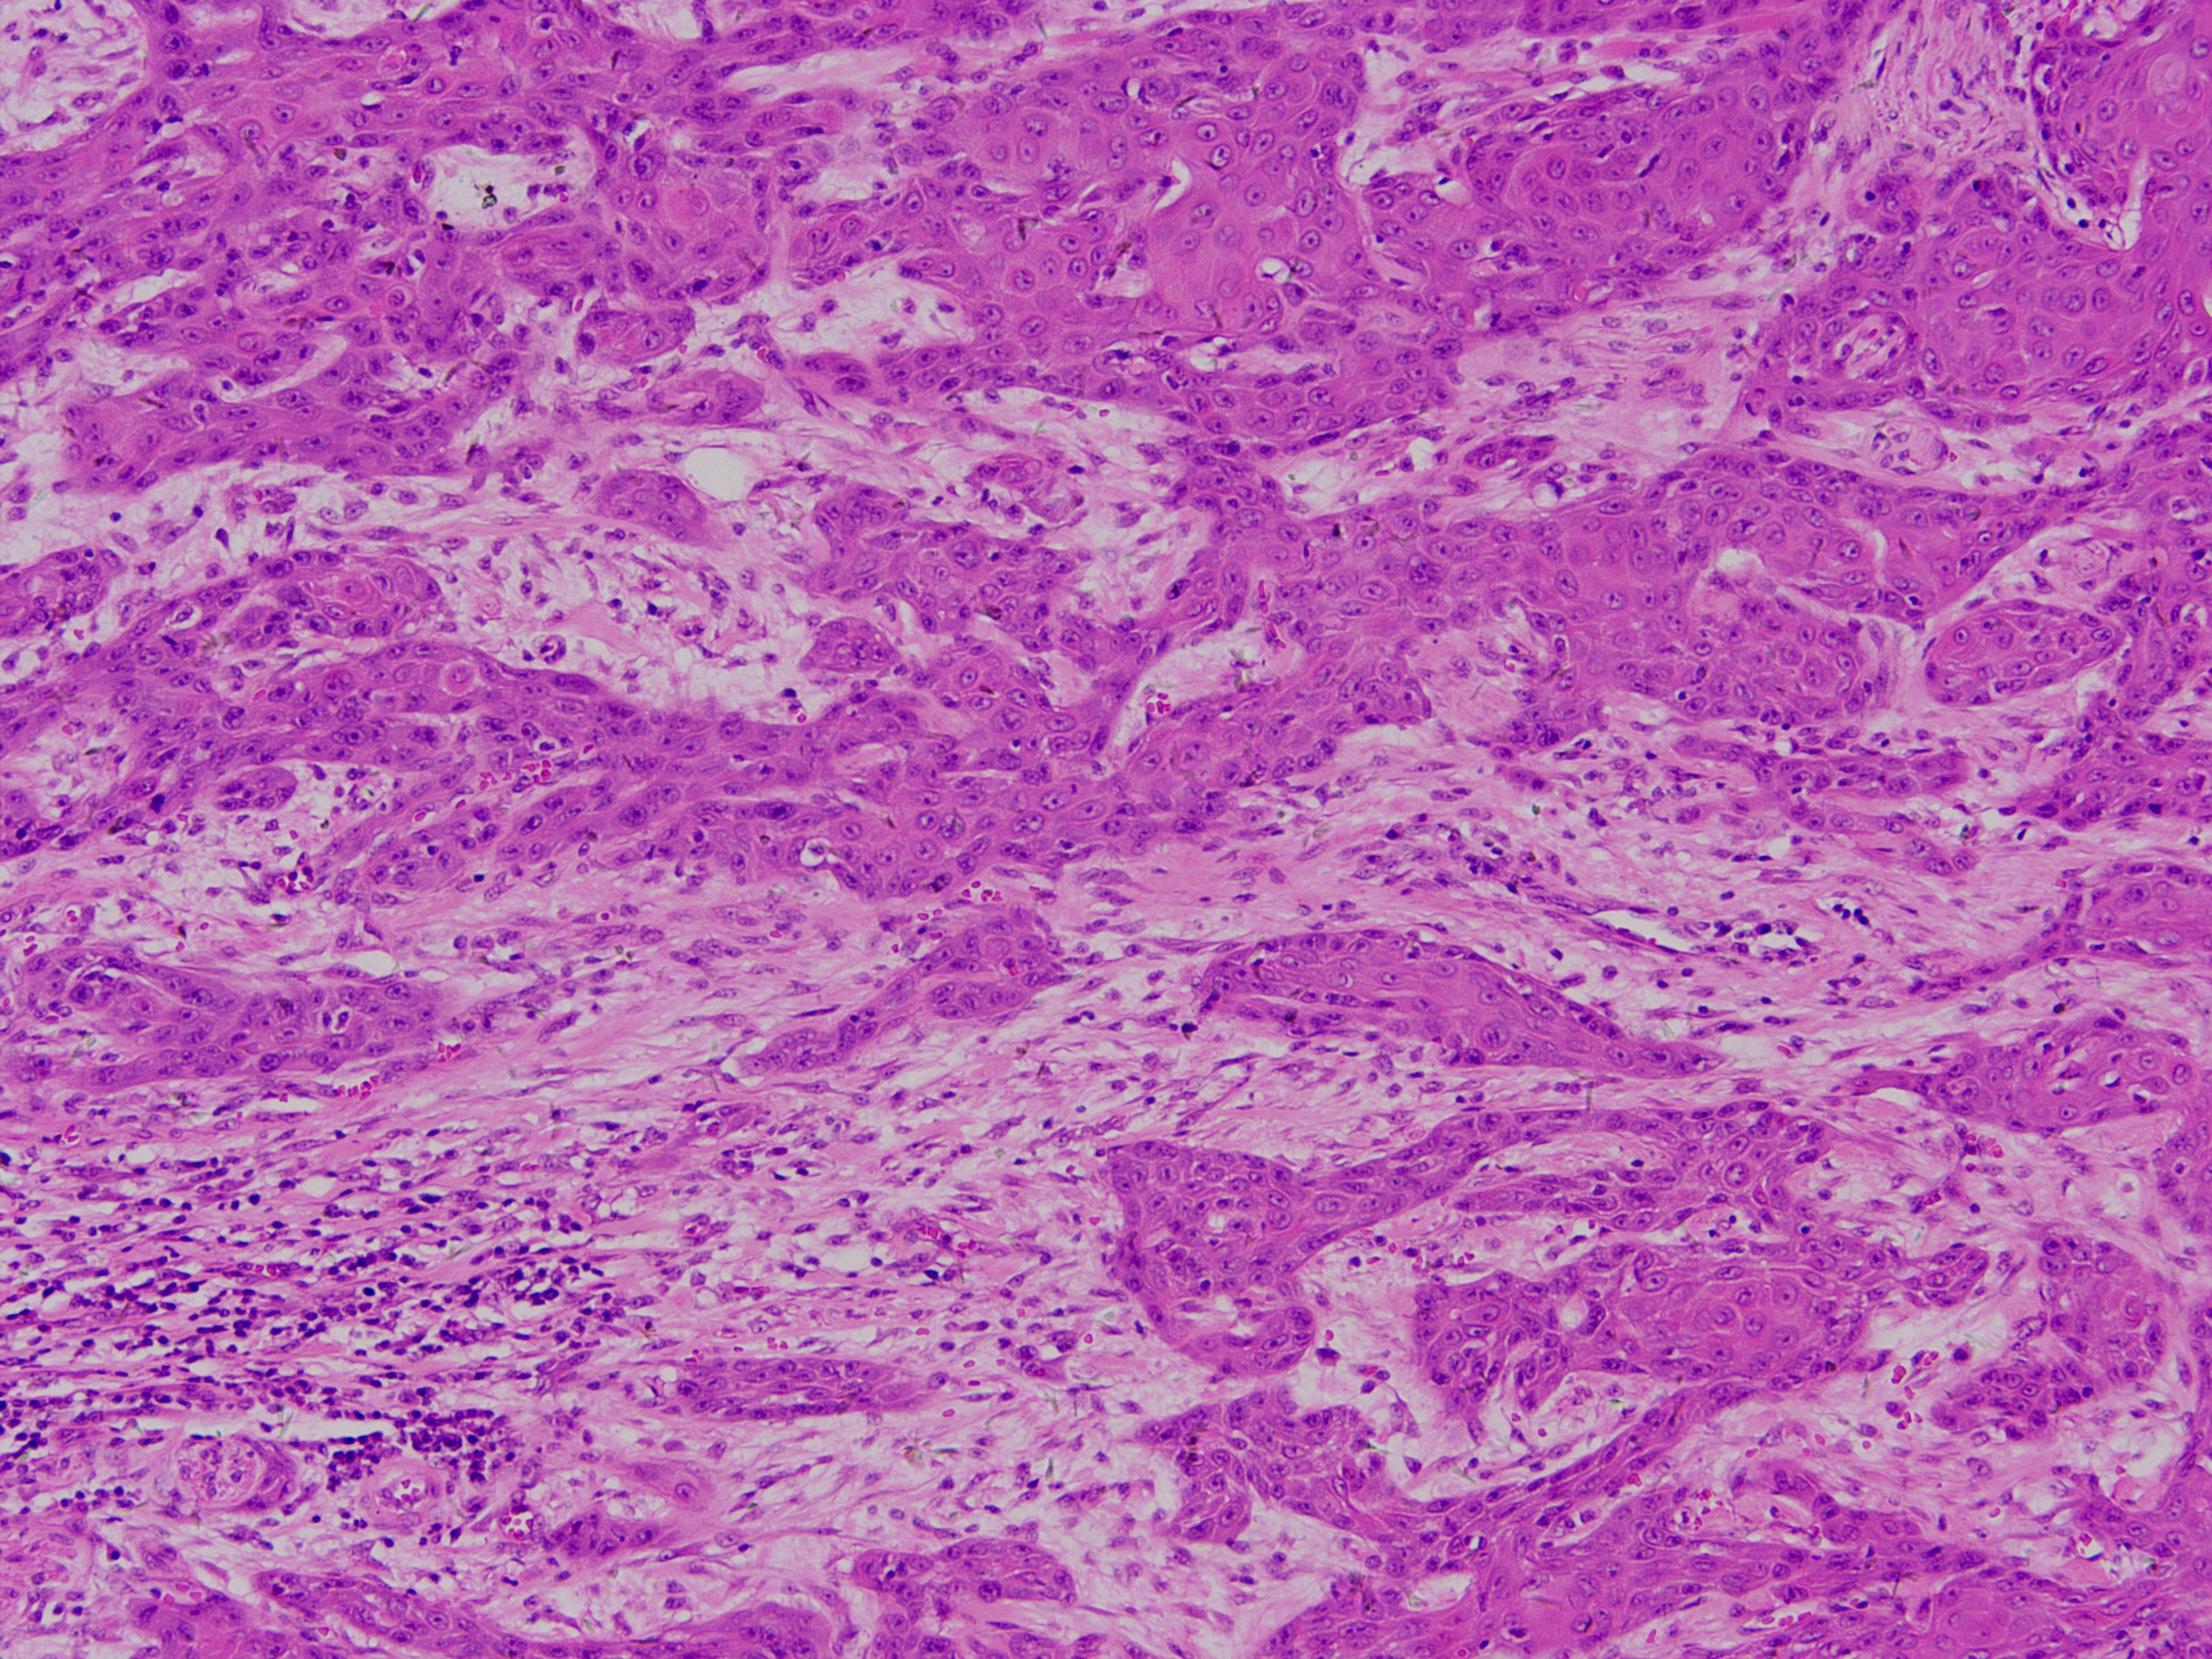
Above: original magnification x100.
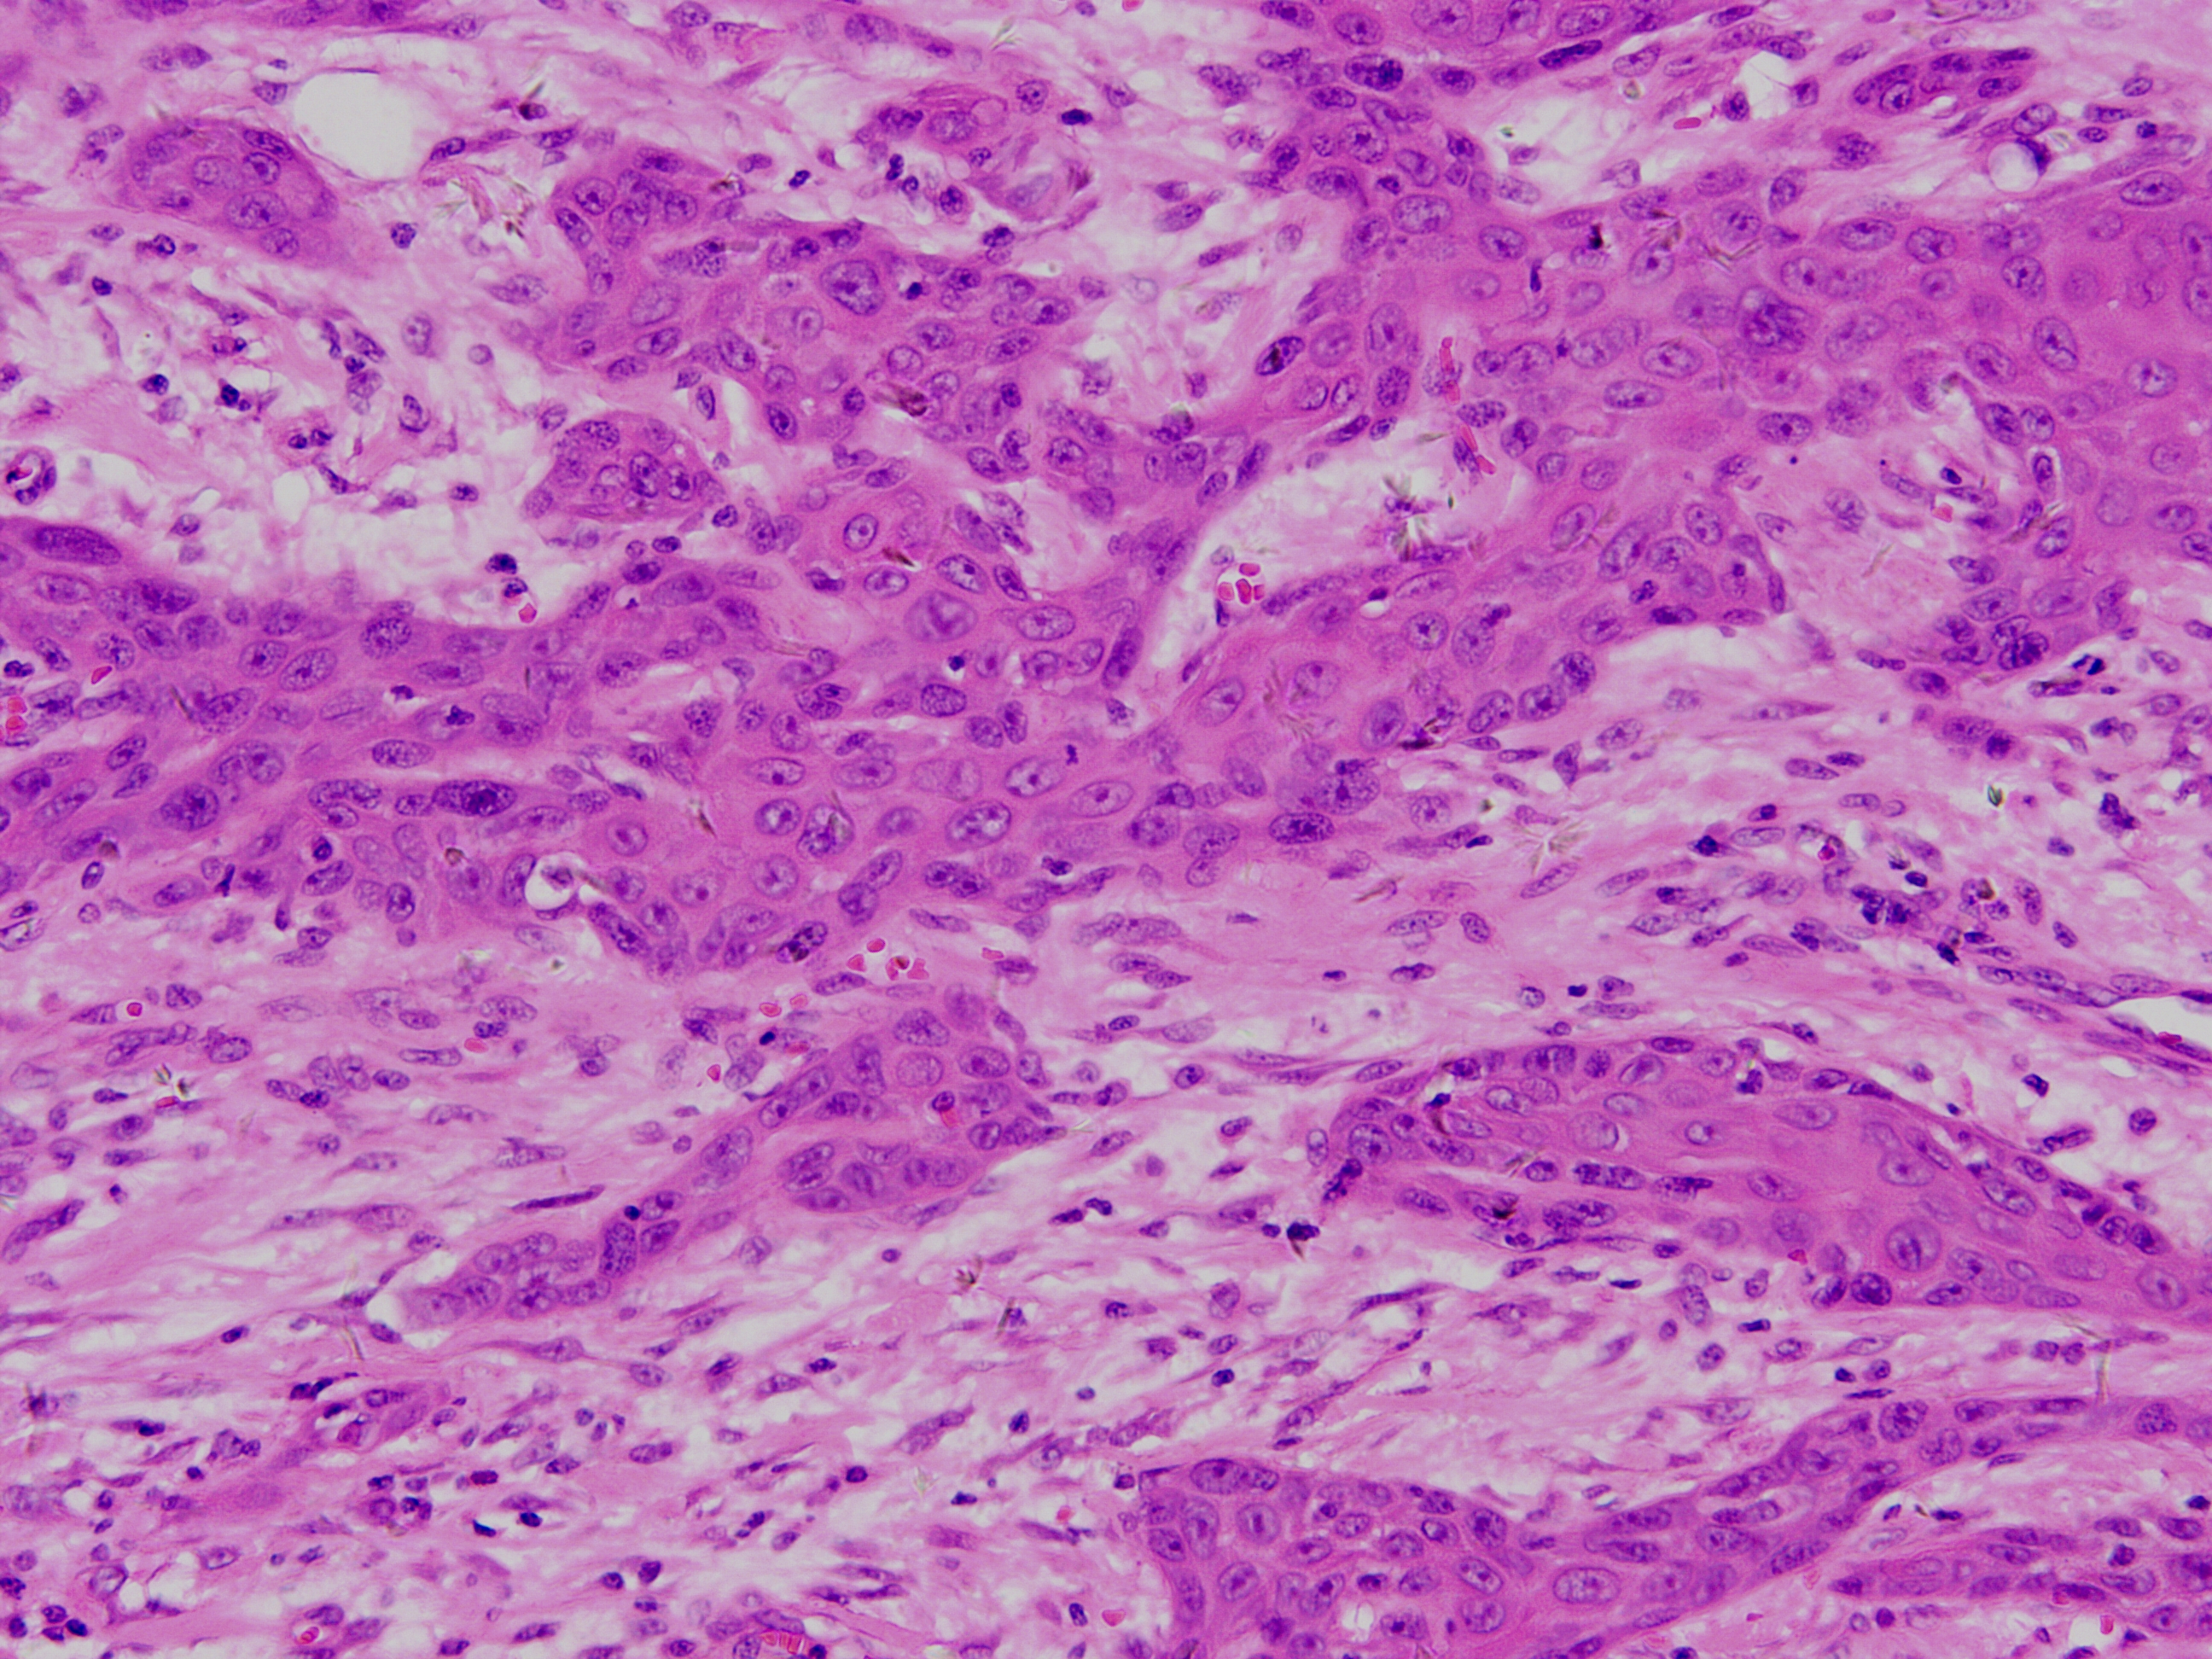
Above: original magnification x200.
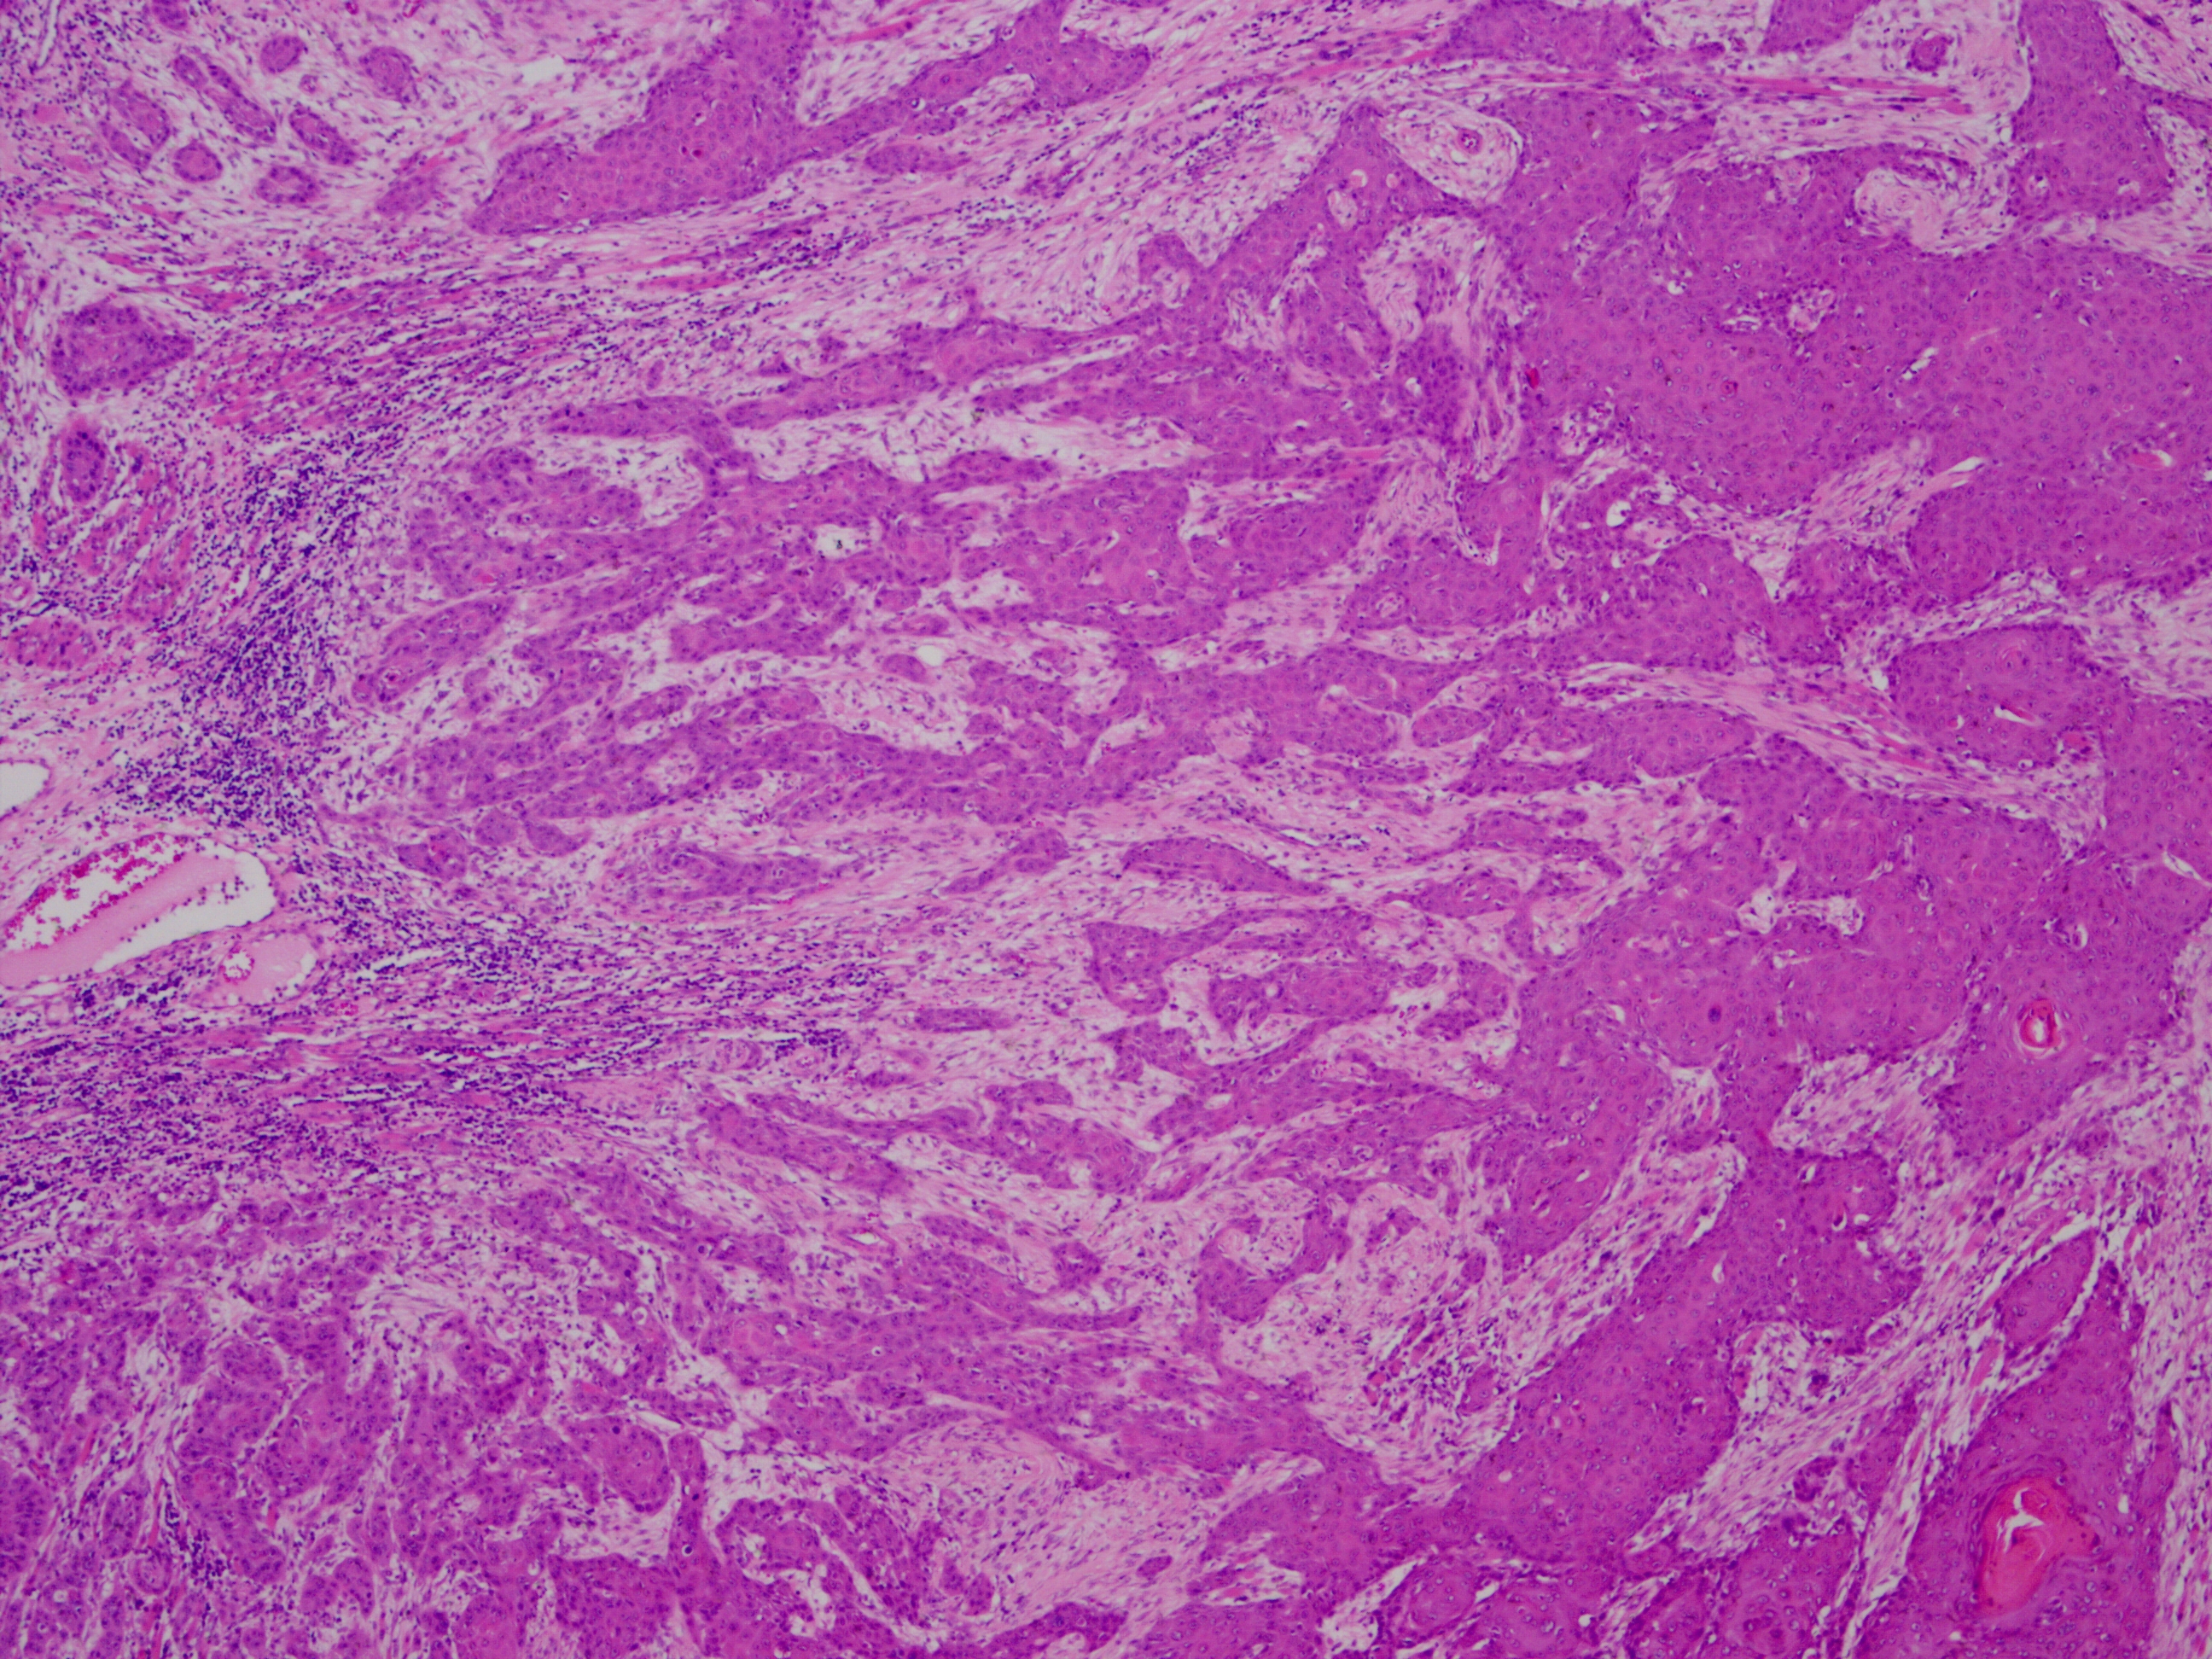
Above: original magnification x40.
Hematoxylin and eosin section from the tongue, with the core of the tumor photographed through the microscope.
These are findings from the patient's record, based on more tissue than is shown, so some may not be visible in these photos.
The recorded diagnosis is squamous cell carcinoma (SCC), moderately differentiated. Recorded findings include metastasis to head and neck lymph nodes. There is no record of vascular invasion or perineural invasion. The surgical margin was negative.